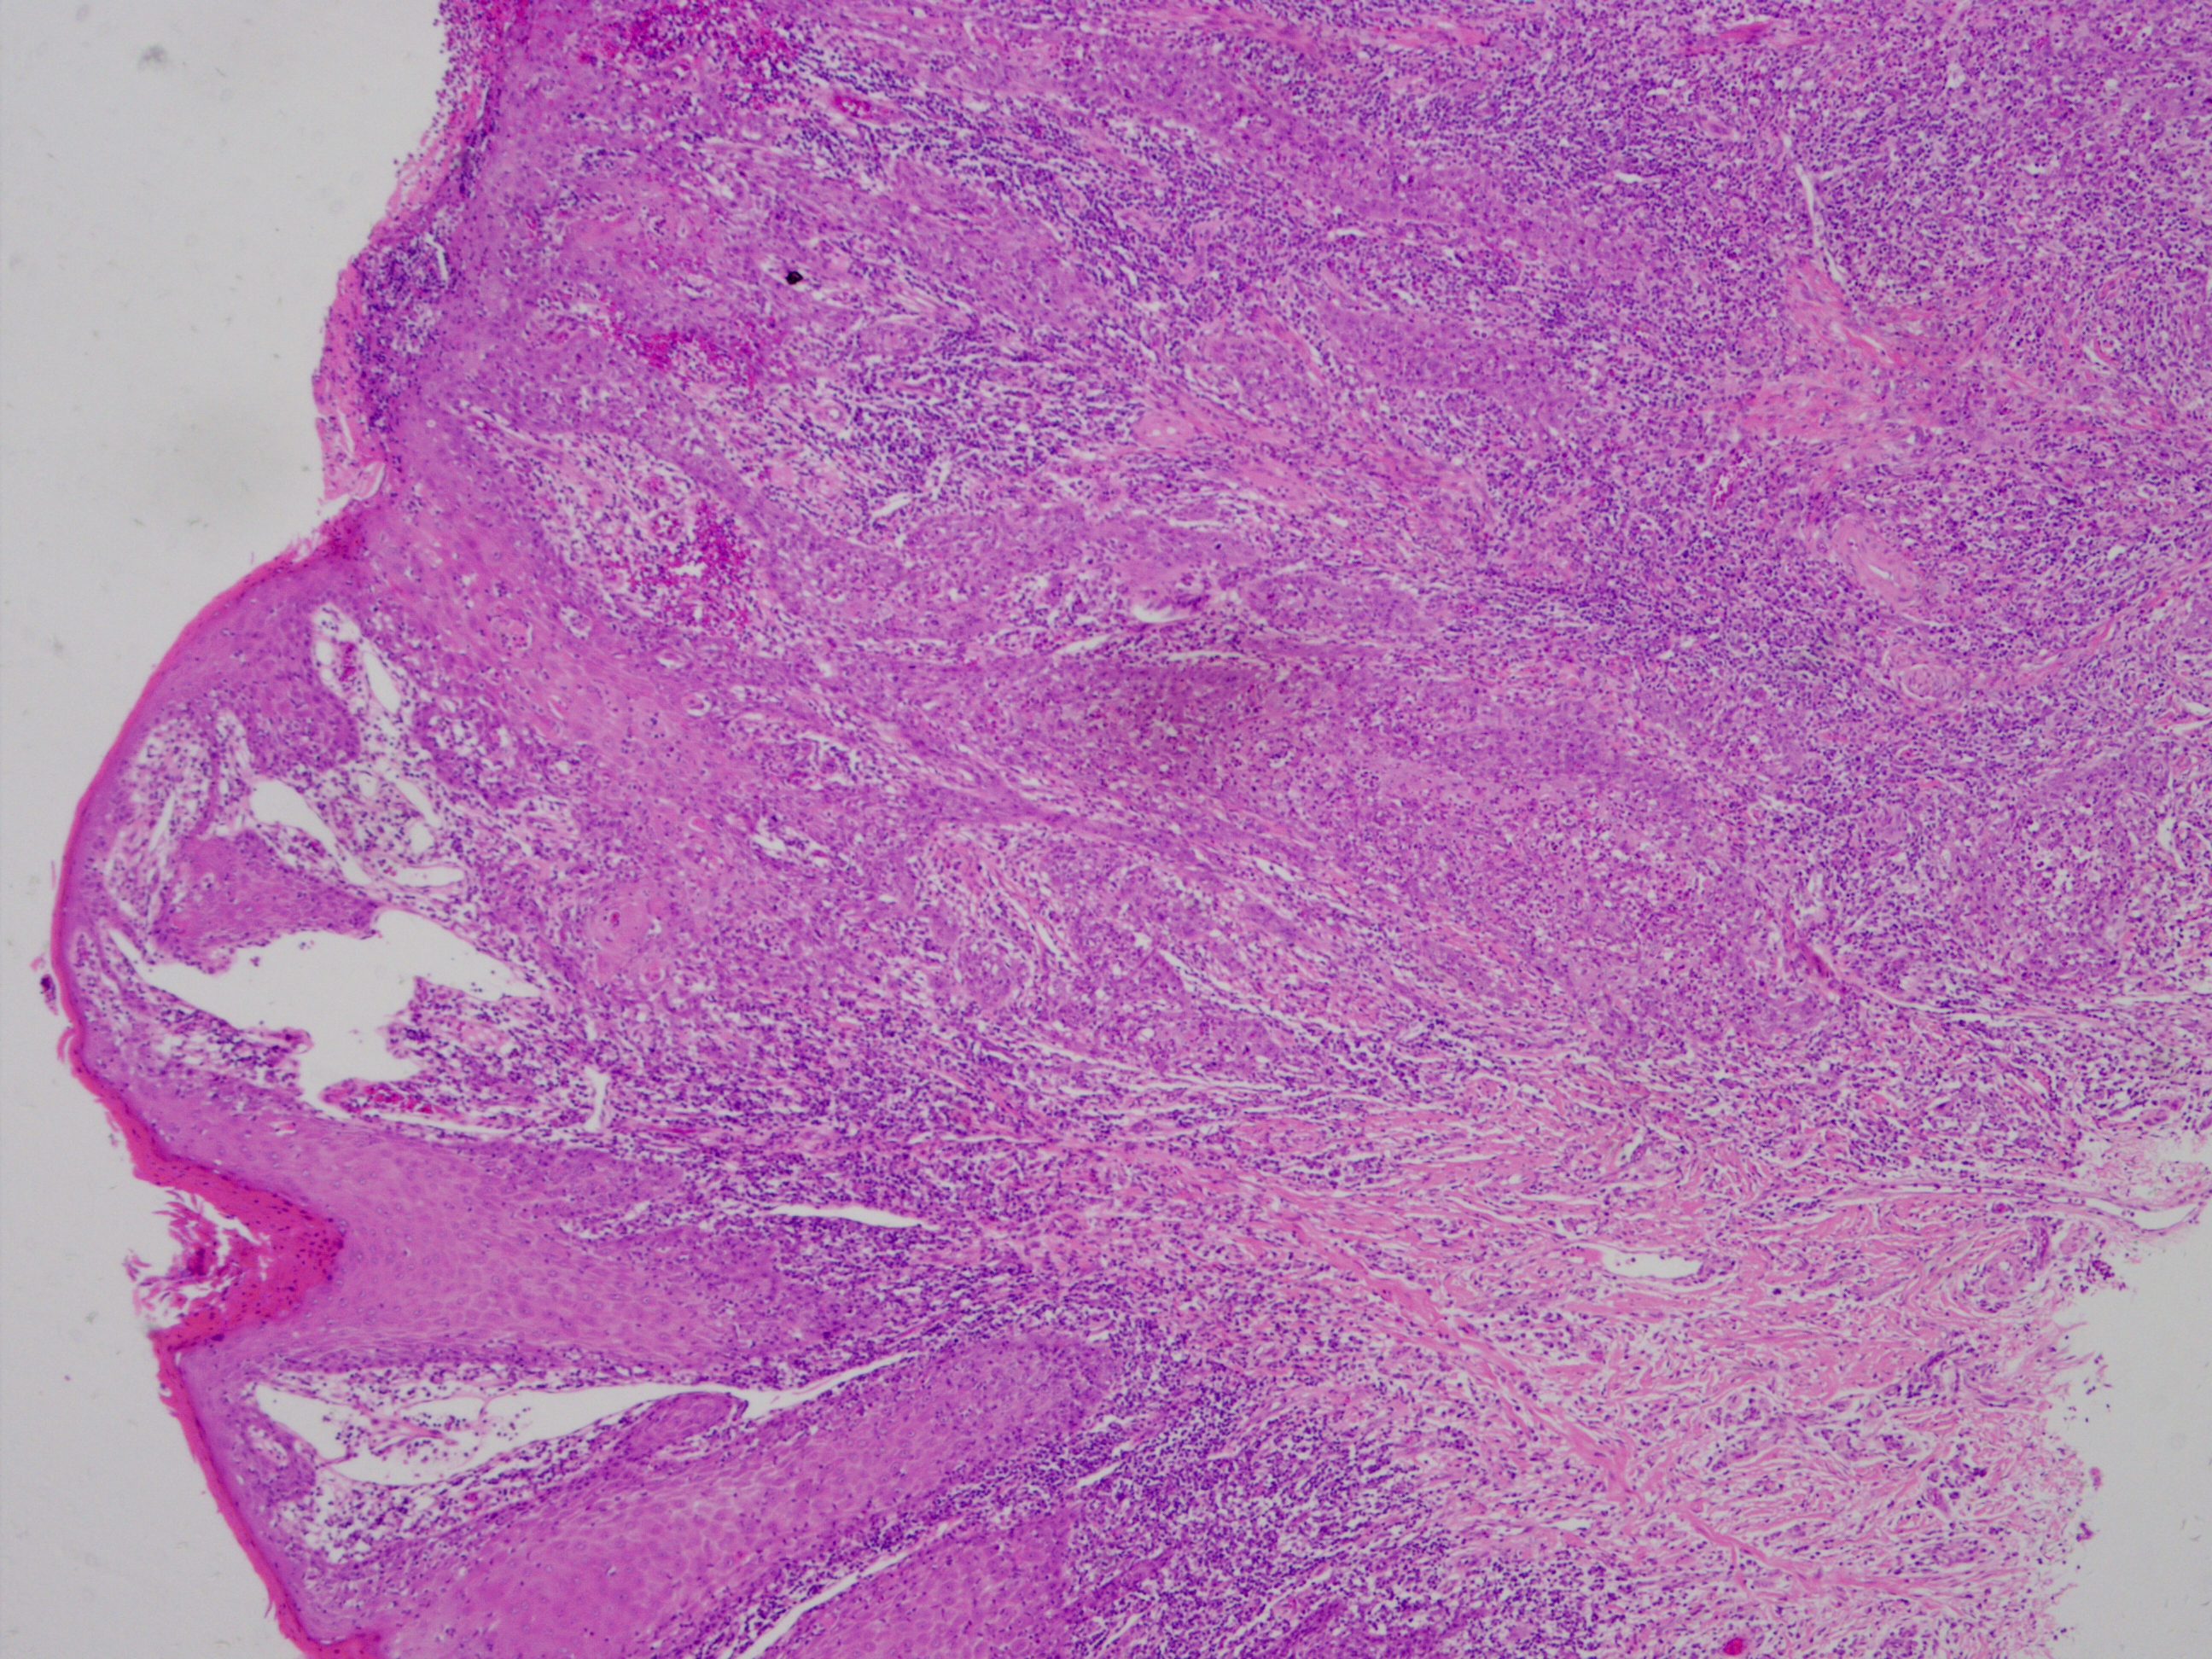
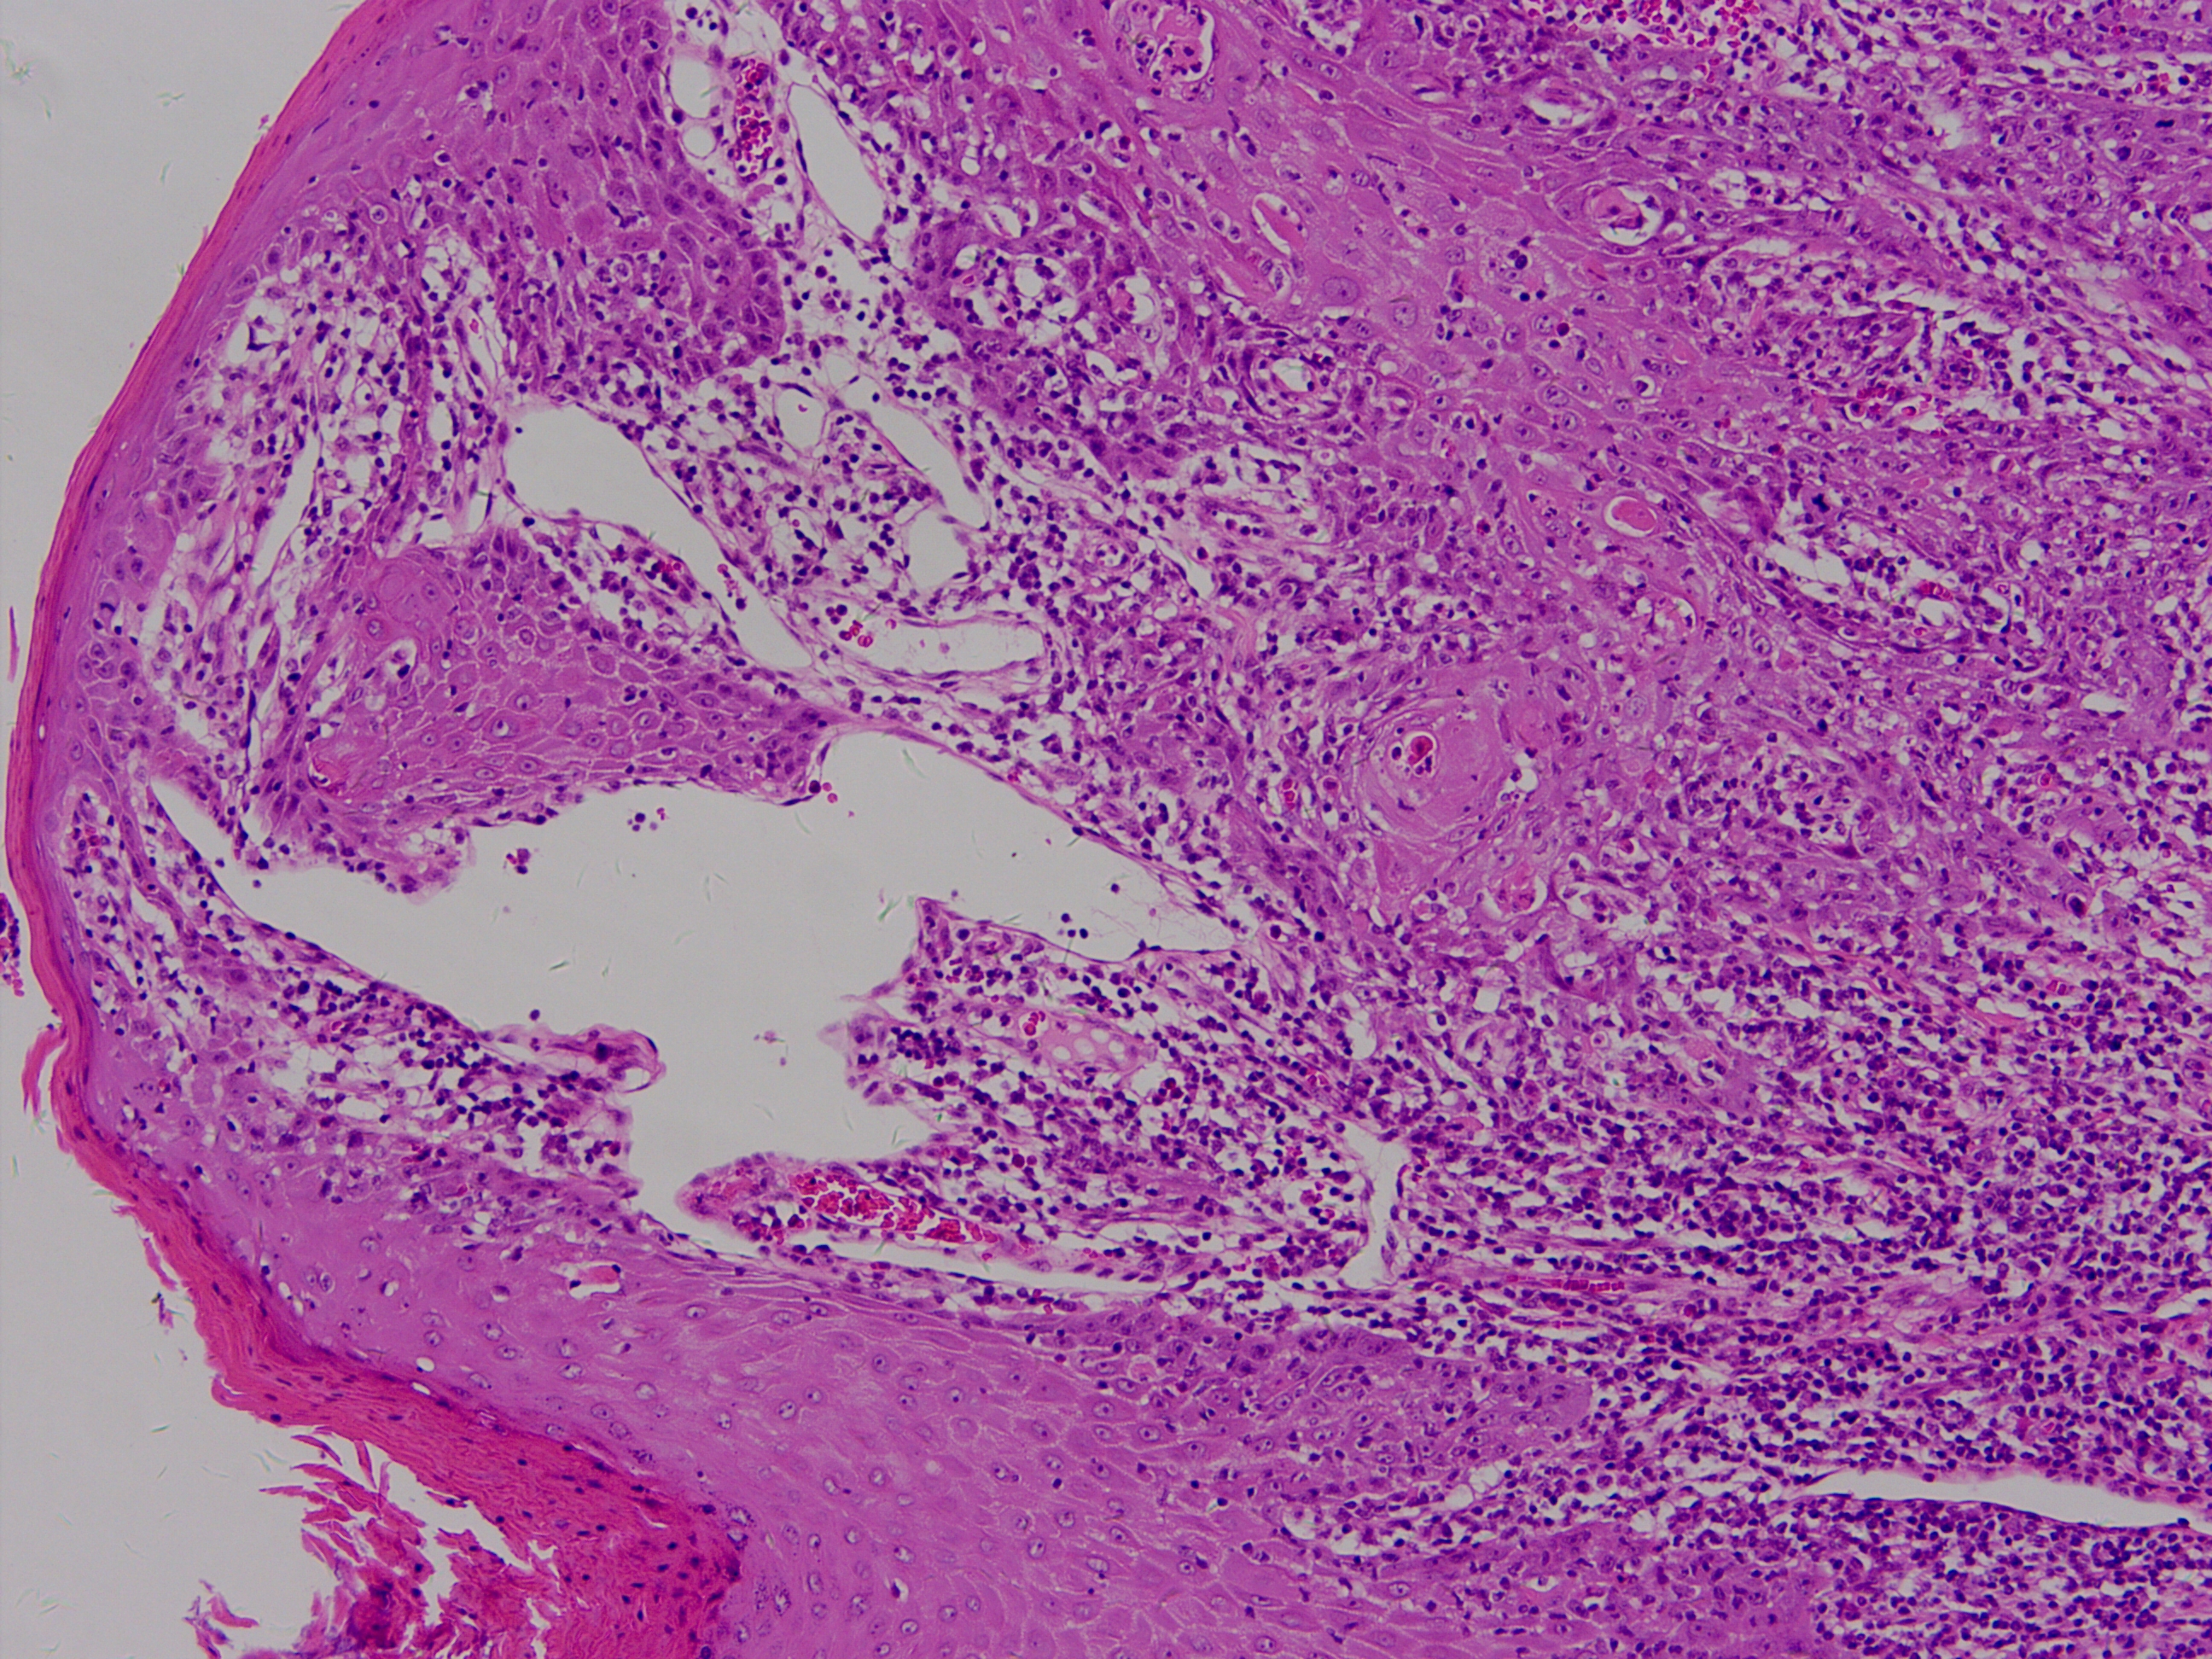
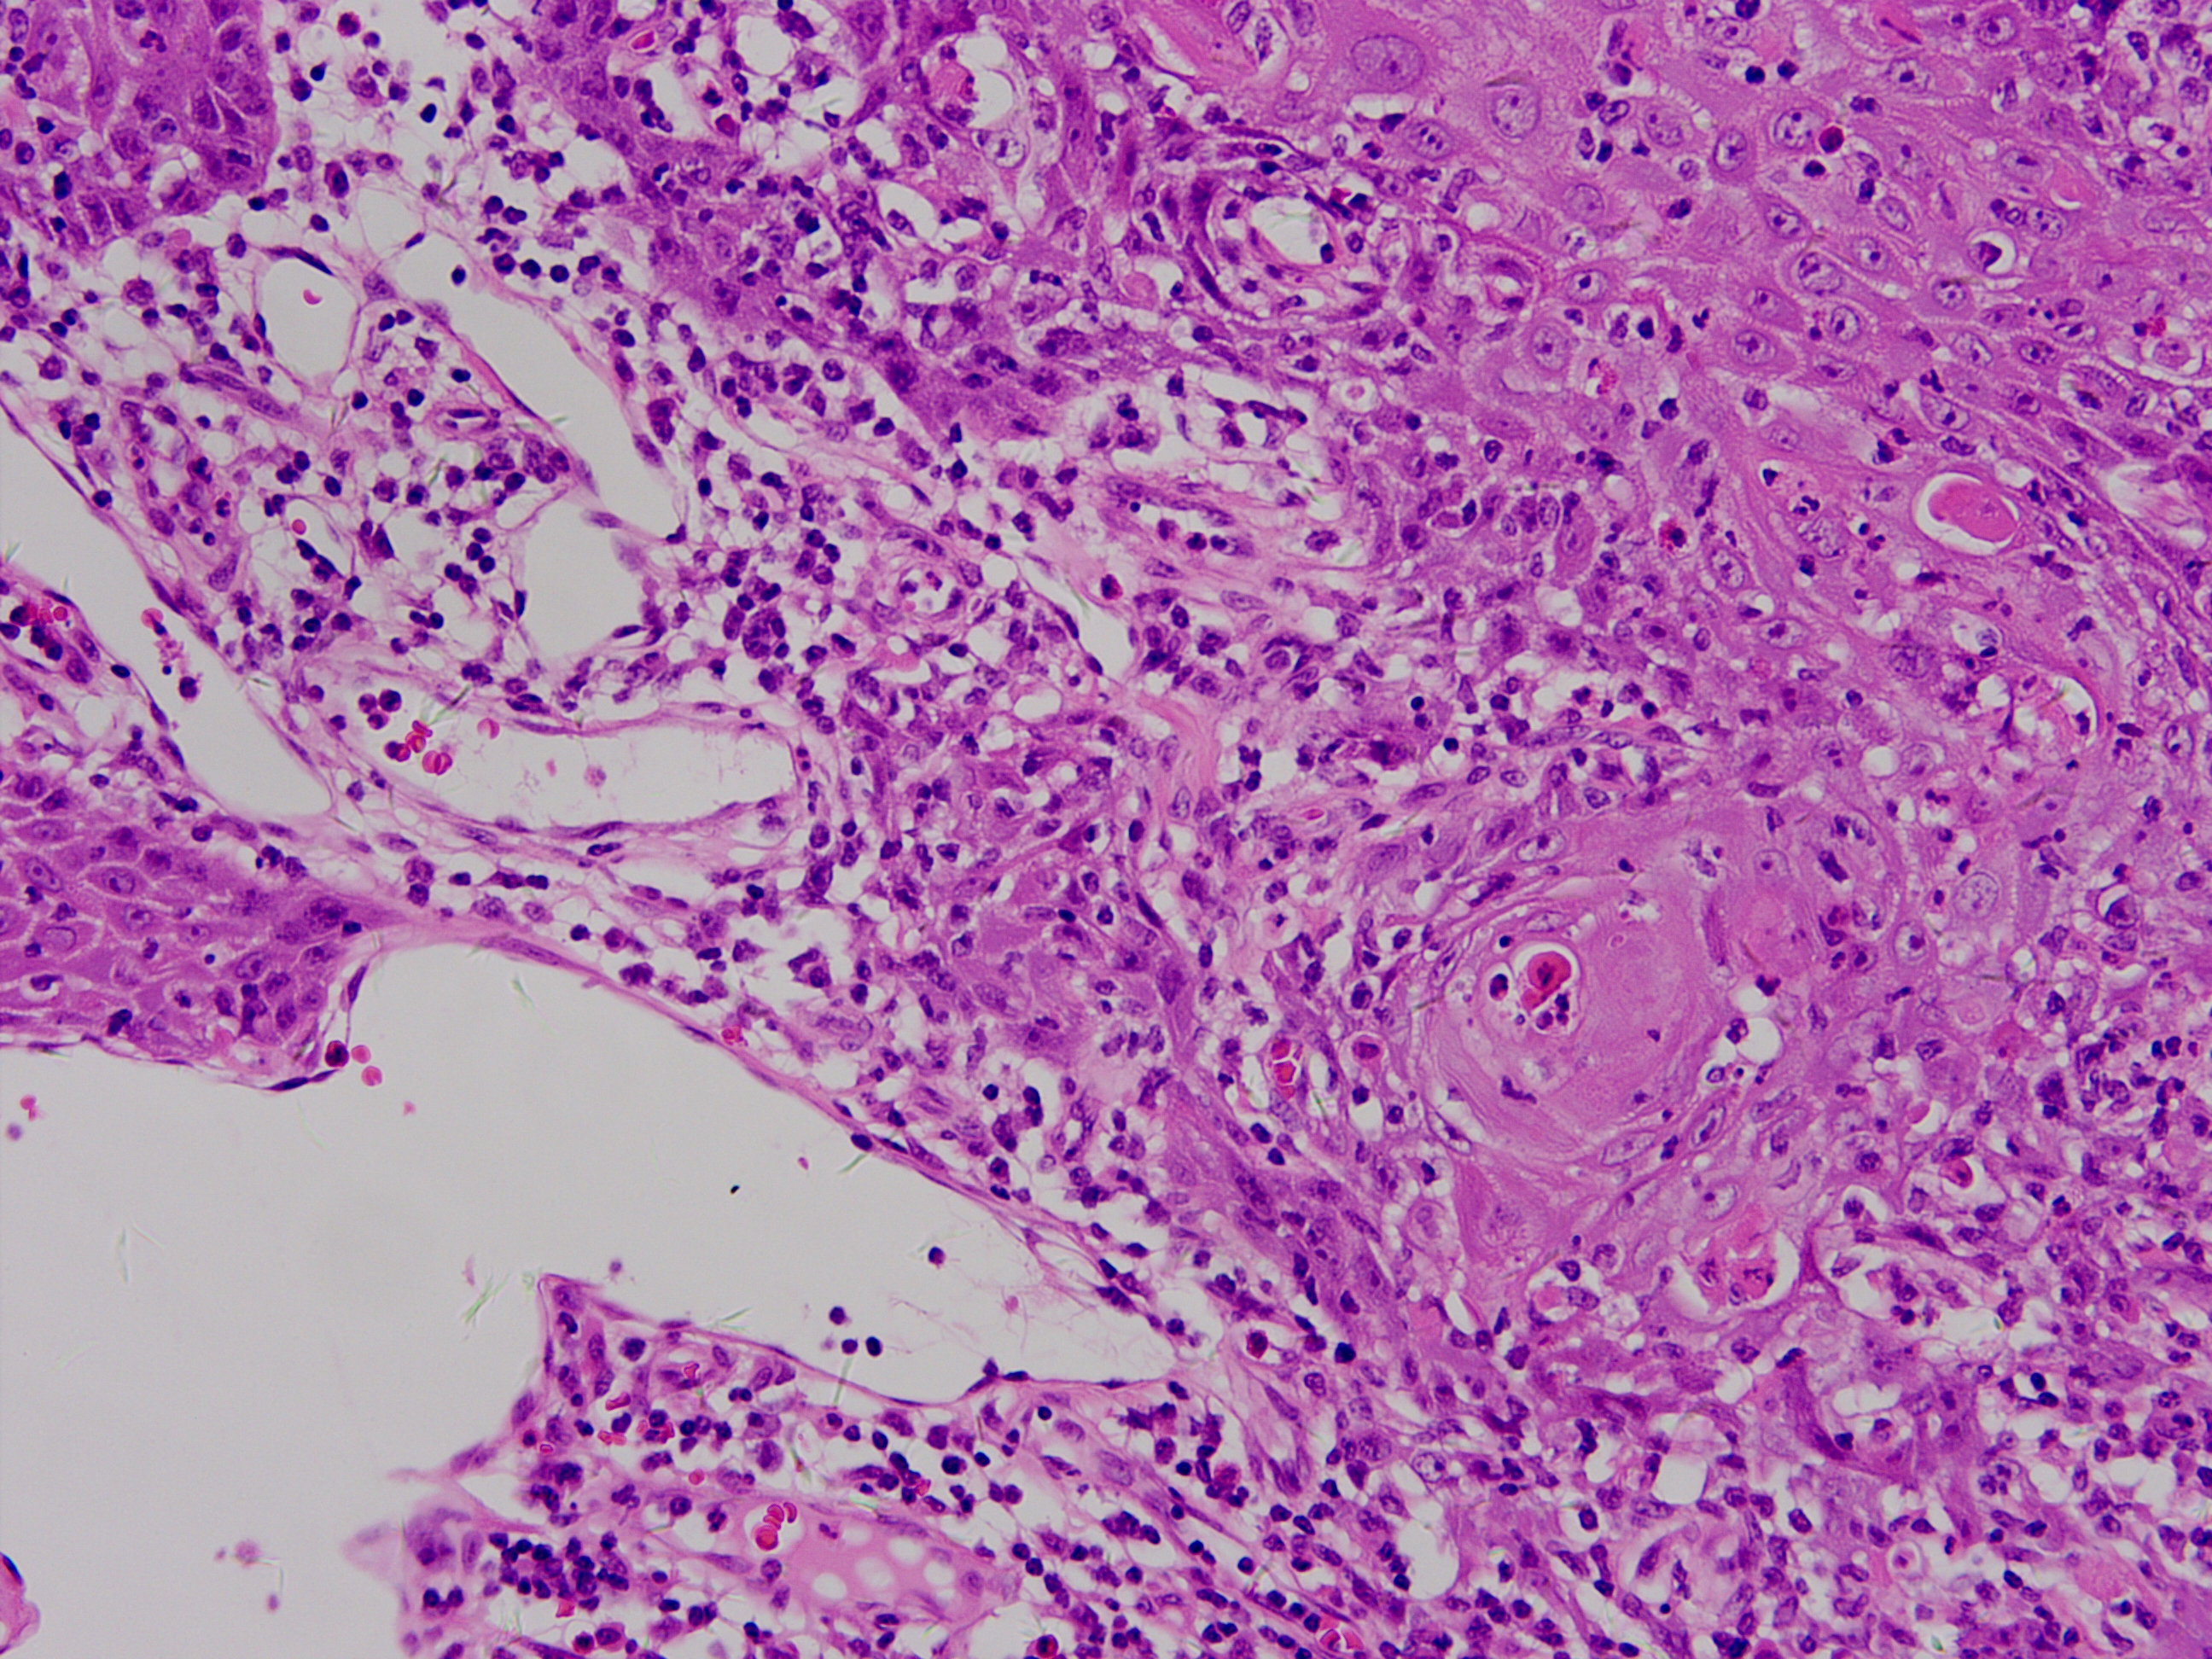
Histology of a lesion of the gingiva or jaw (H&E). The pathologist photographed the tumor using 4x, 10x and 20x objectives, in that order.
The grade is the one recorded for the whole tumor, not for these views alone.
The patient's tumor was reported as squamous cell carcinoma, moderately differentiated.